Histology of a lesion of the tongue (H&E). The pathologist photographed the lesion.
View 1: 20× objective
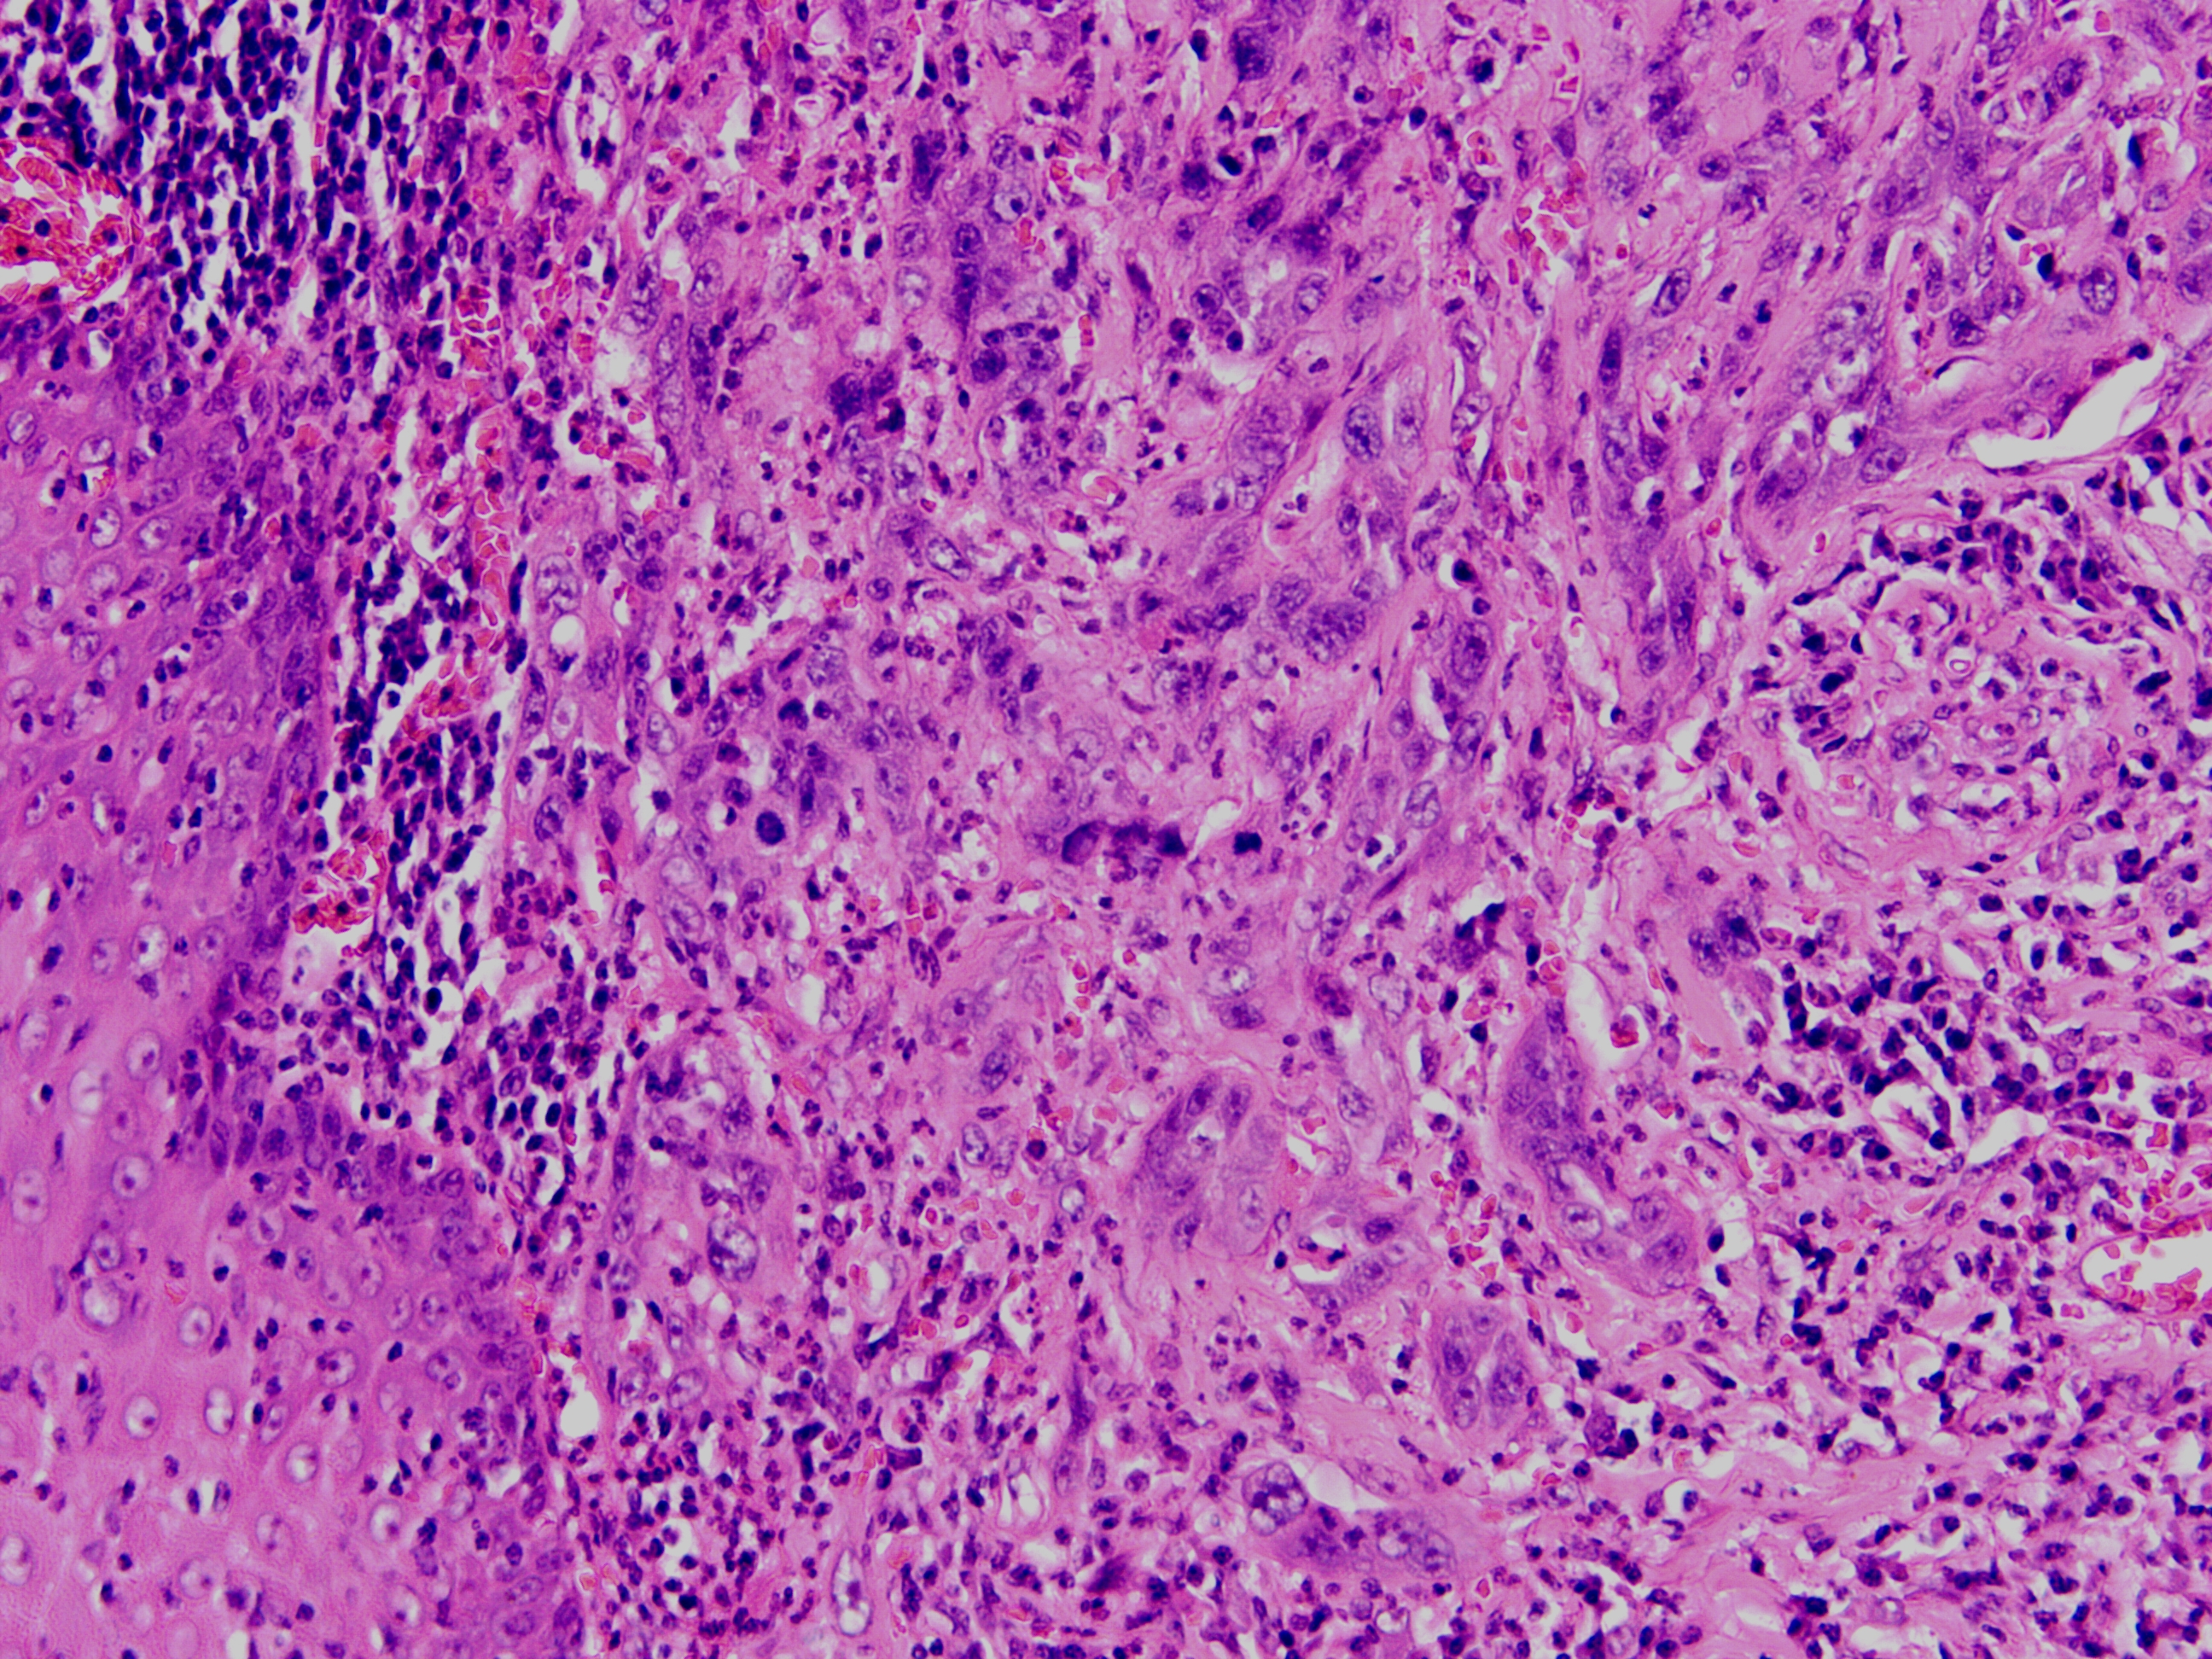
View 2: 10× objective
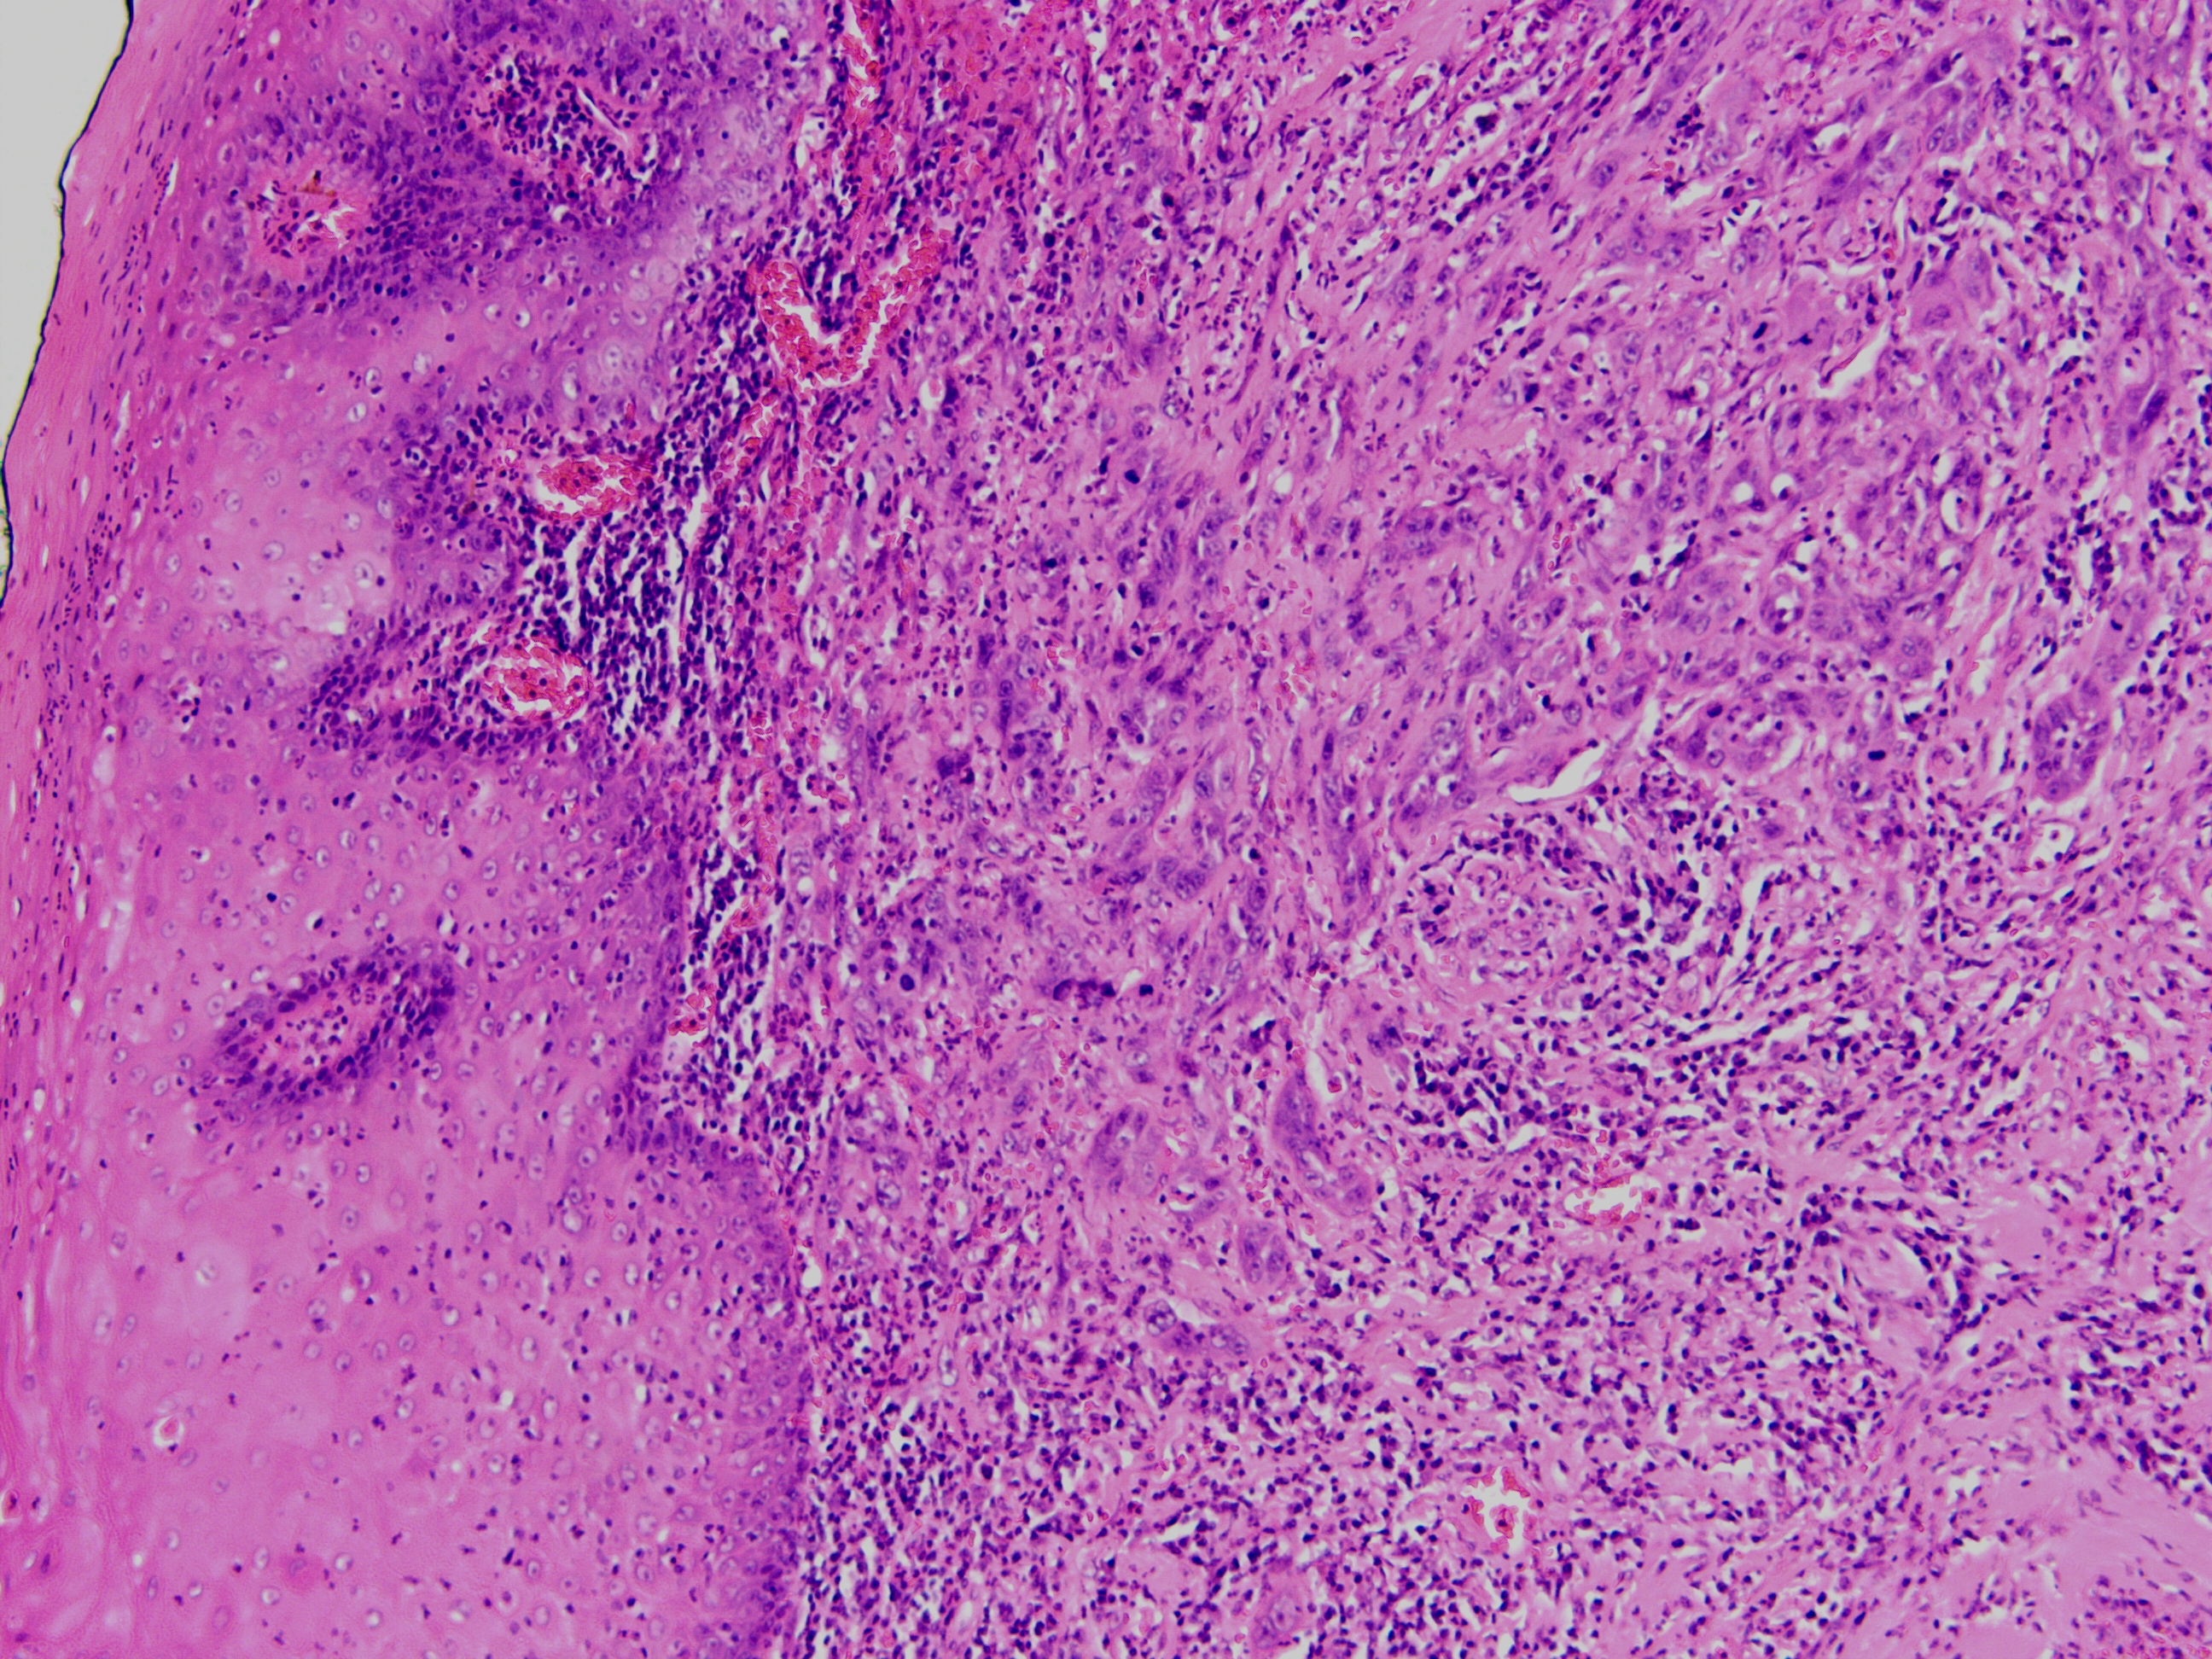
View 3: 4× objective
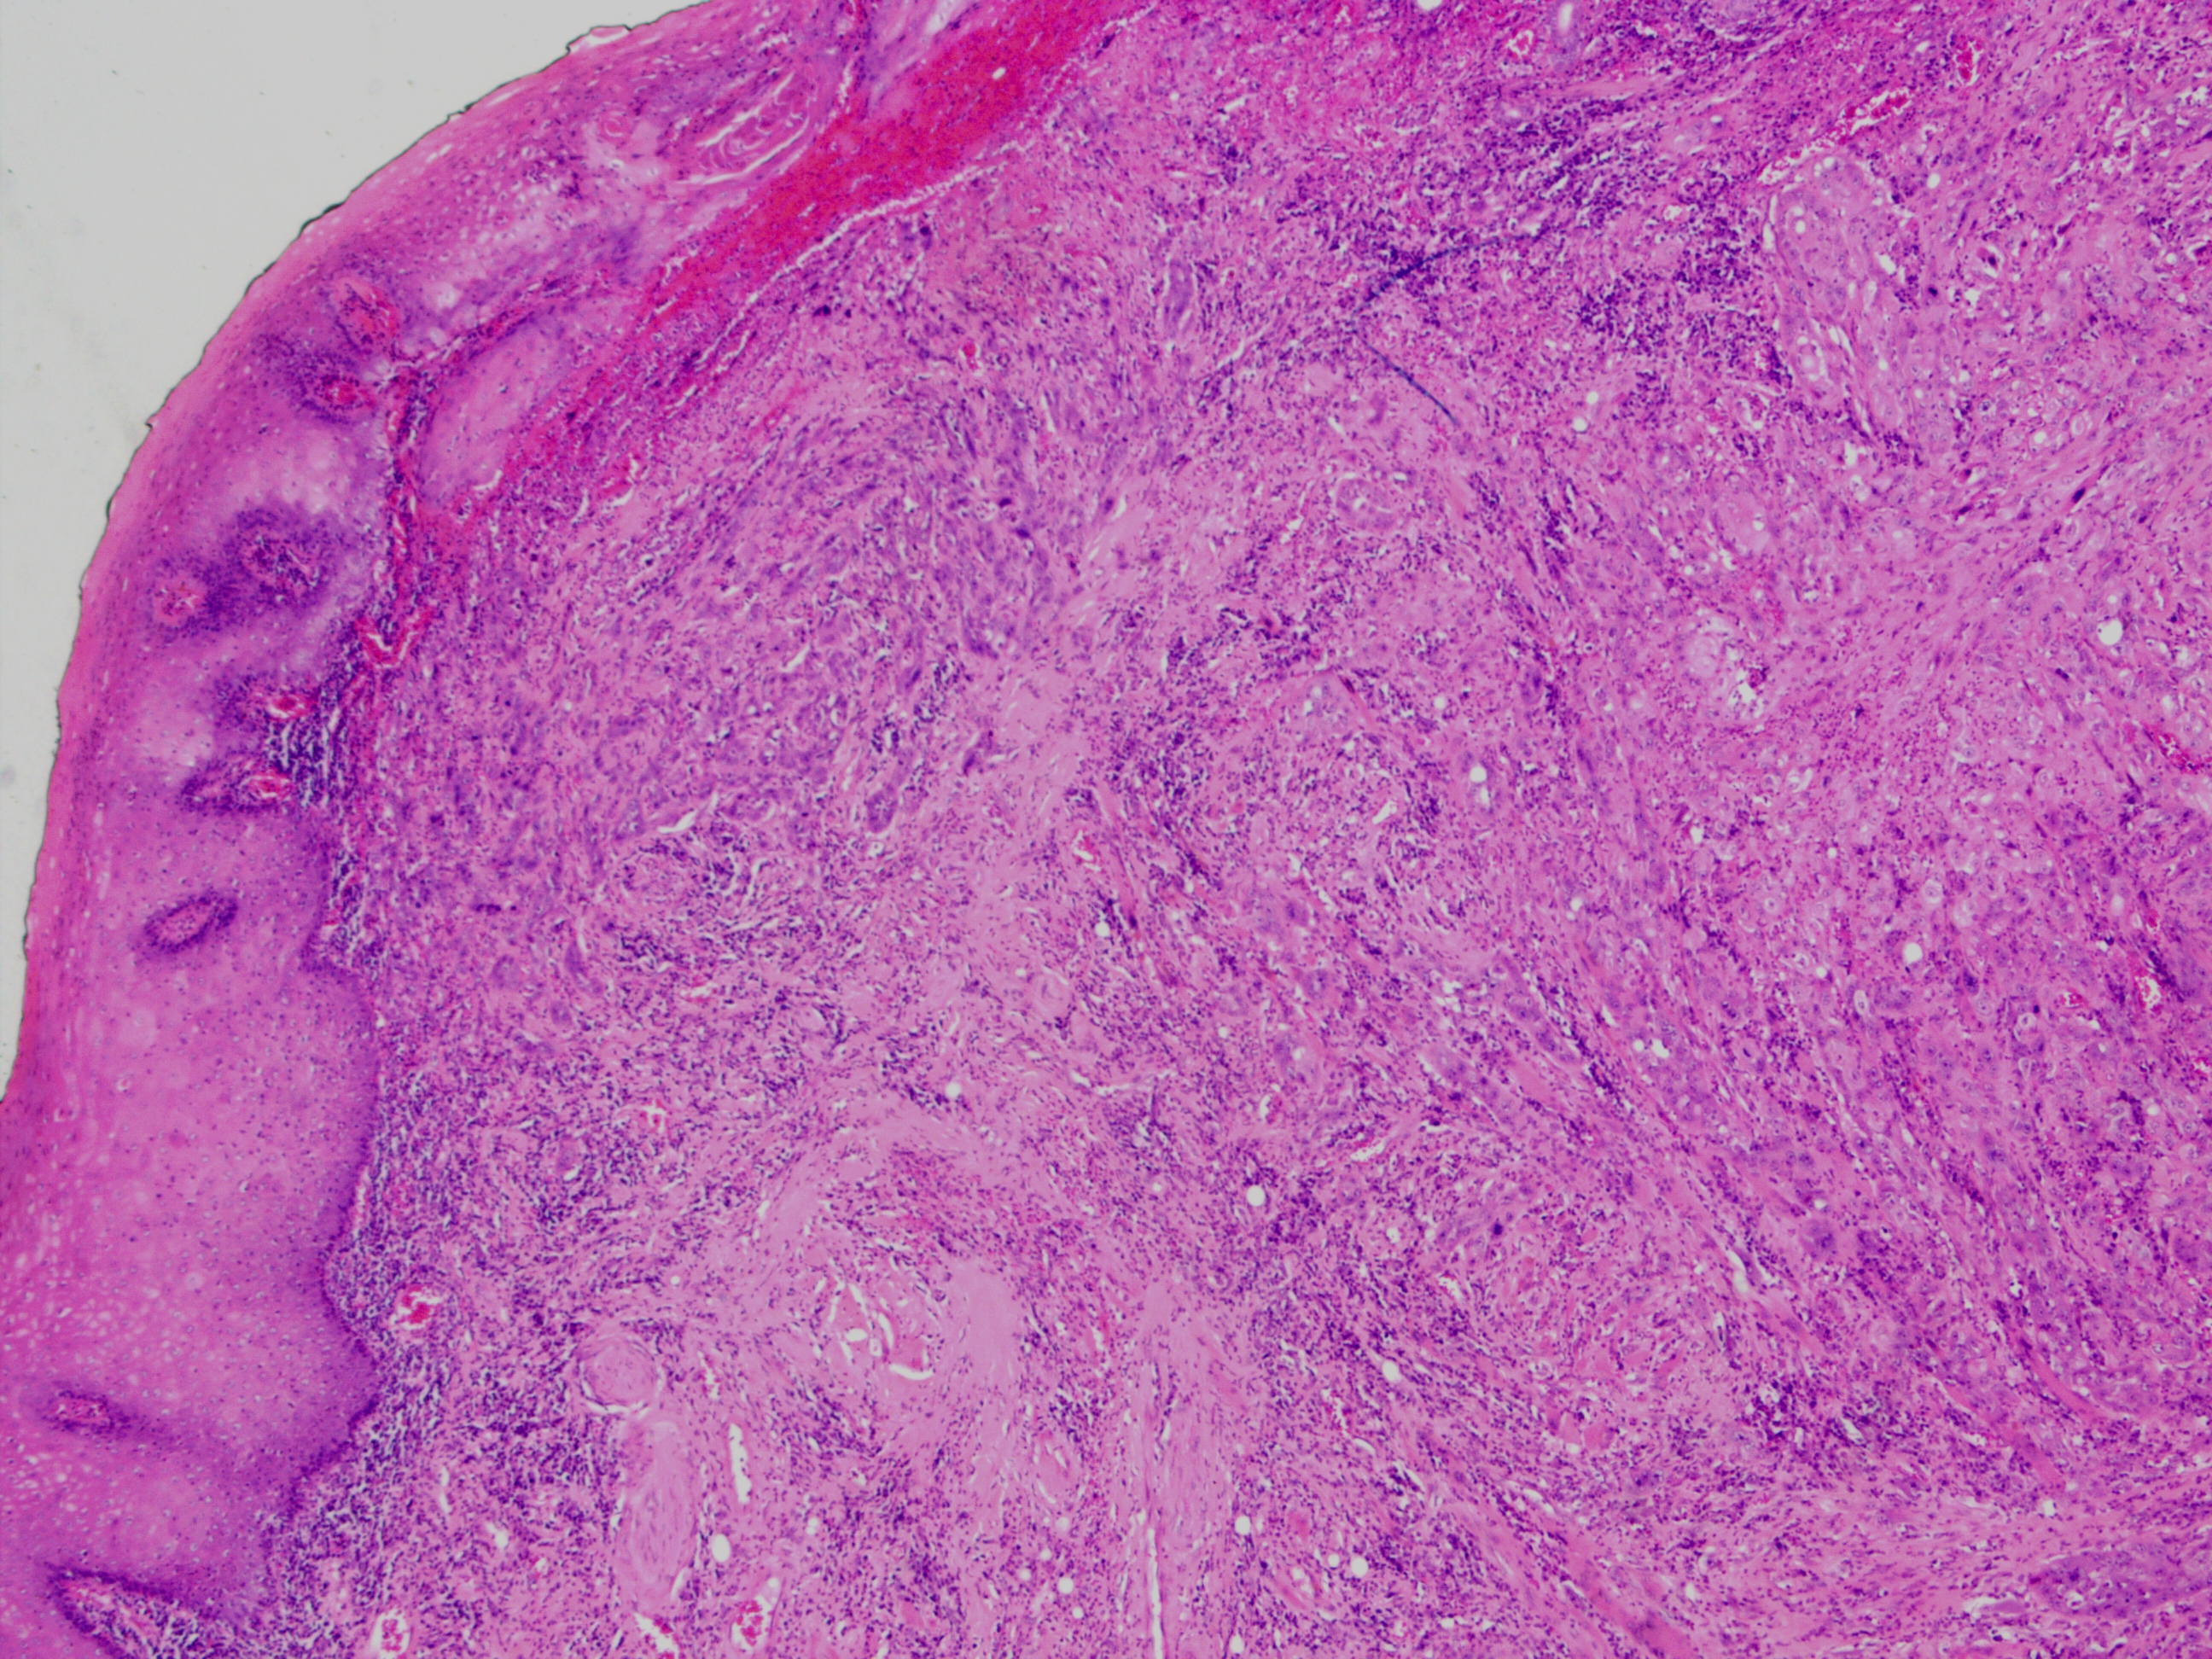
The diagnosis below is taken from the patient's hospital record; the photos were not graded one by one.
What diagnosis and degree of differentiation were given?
Oral squamous cell carcinoma, poorly differentiated.